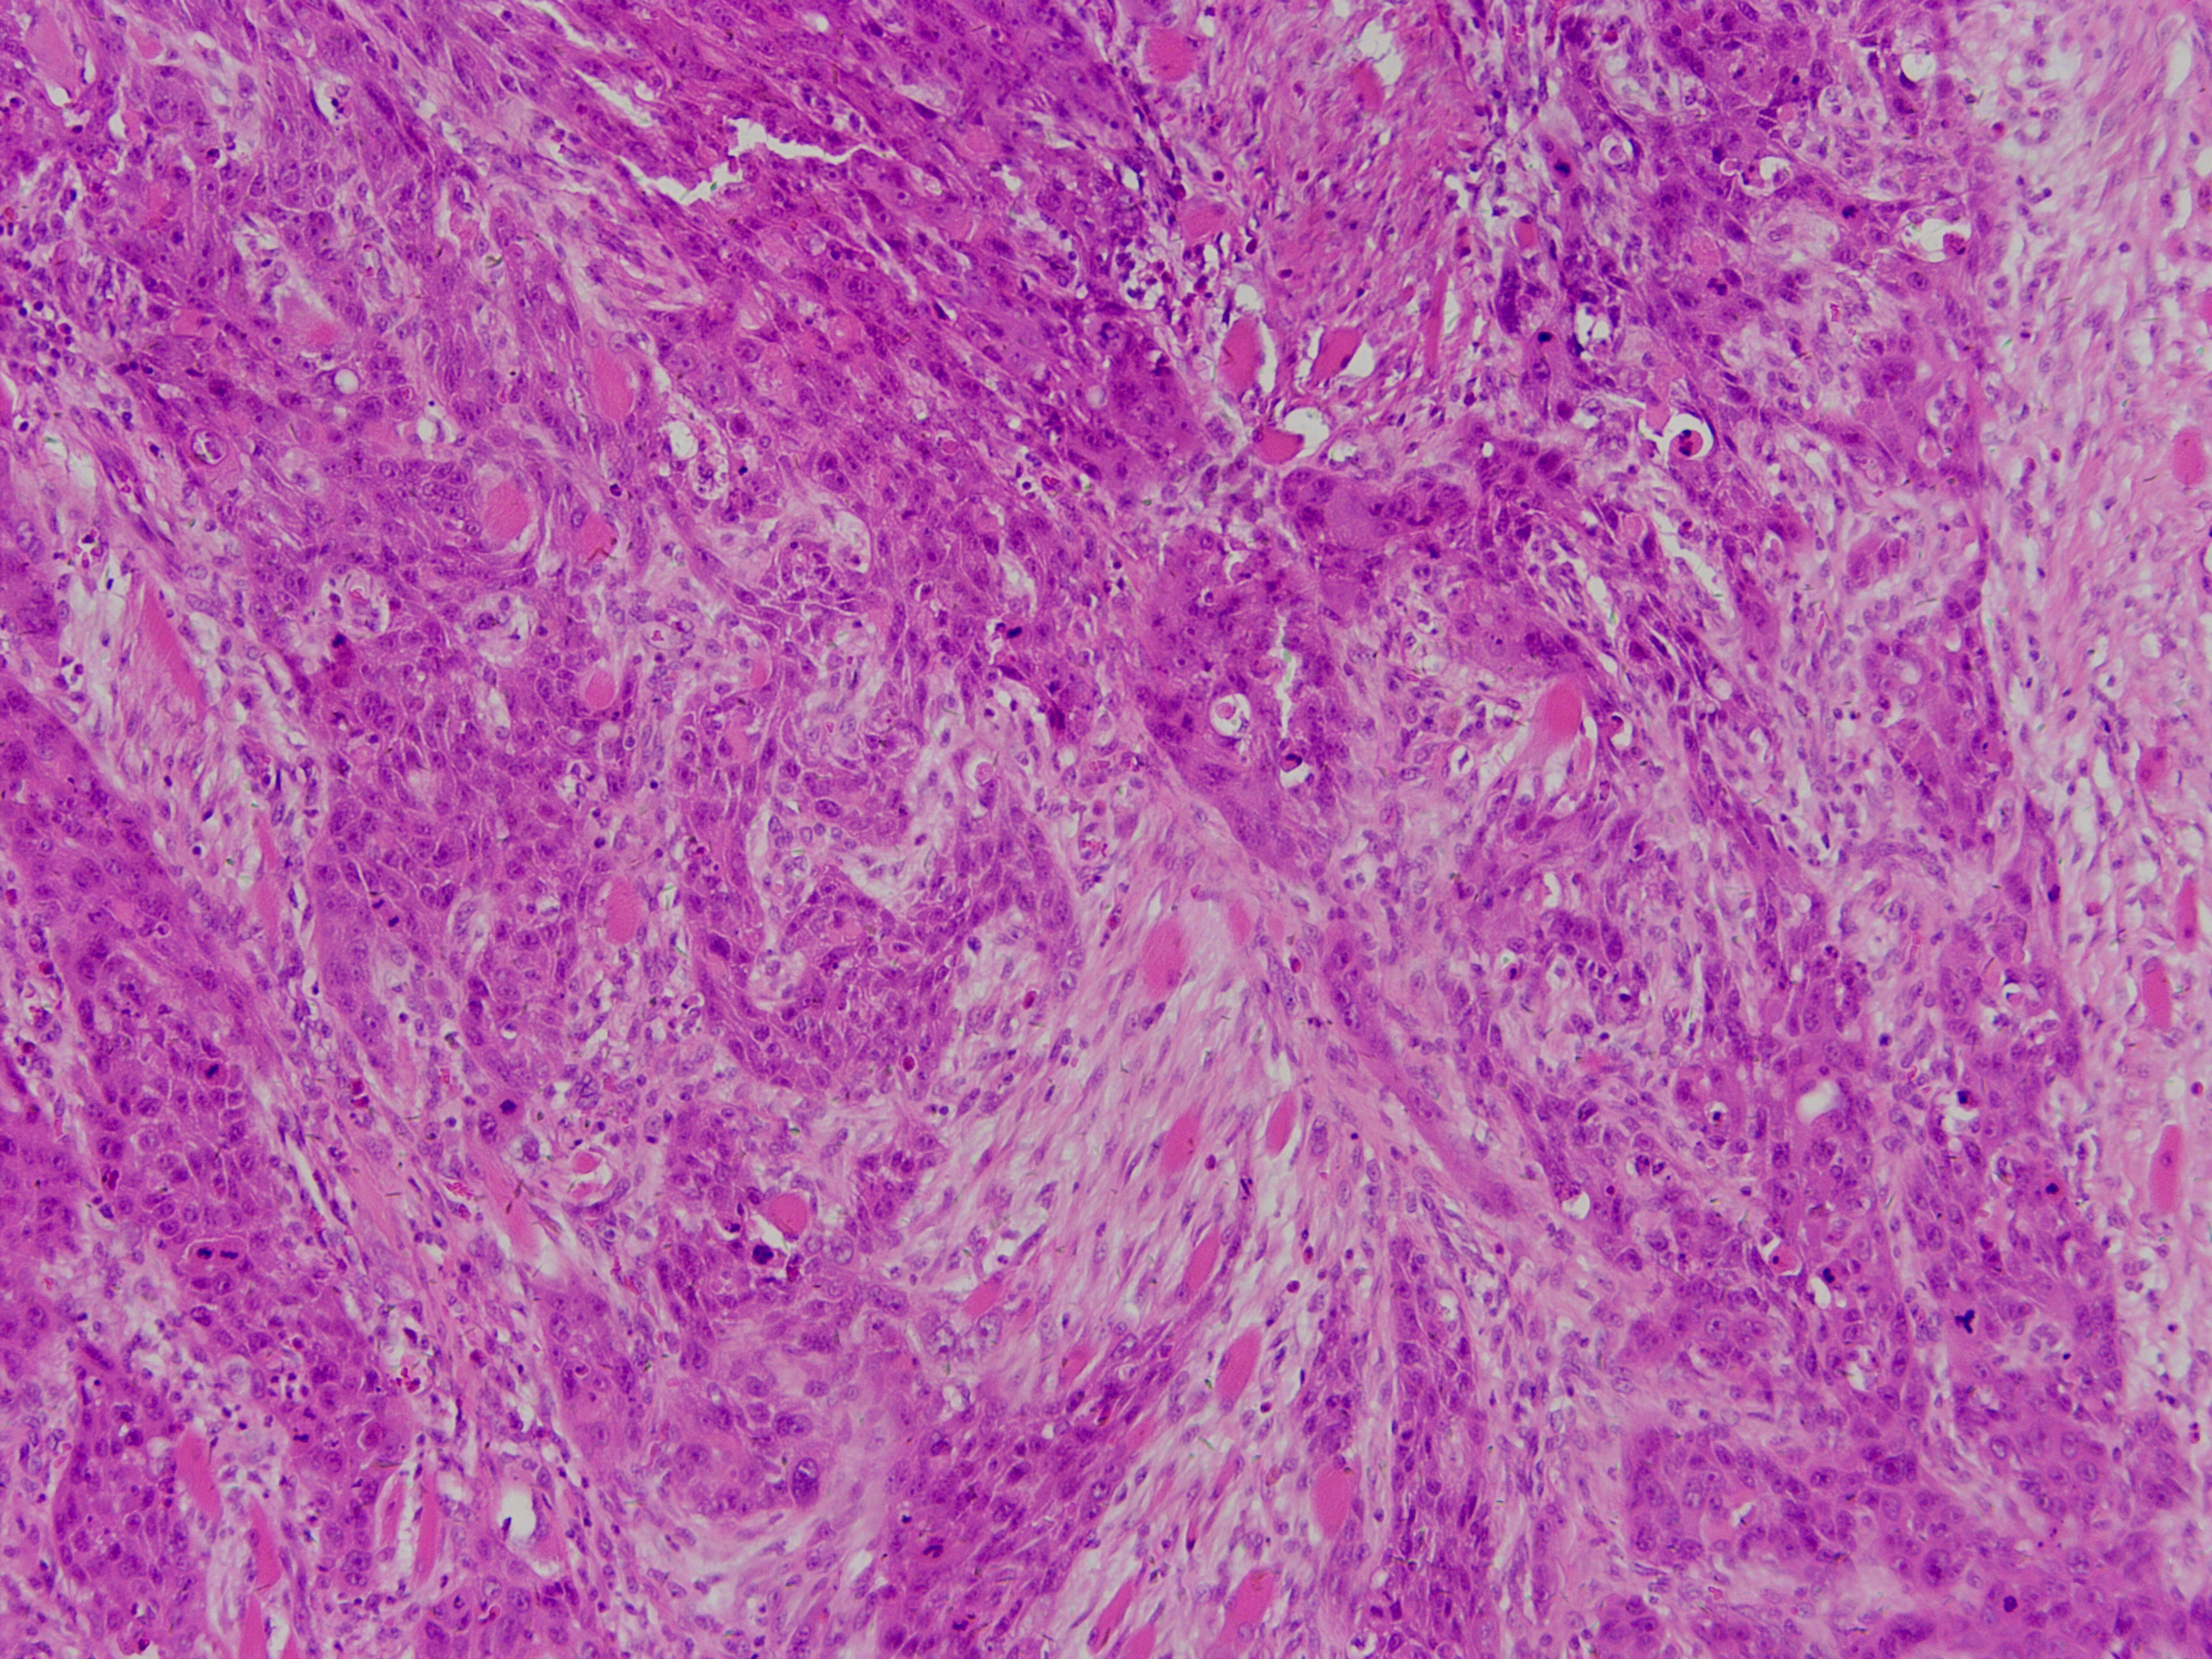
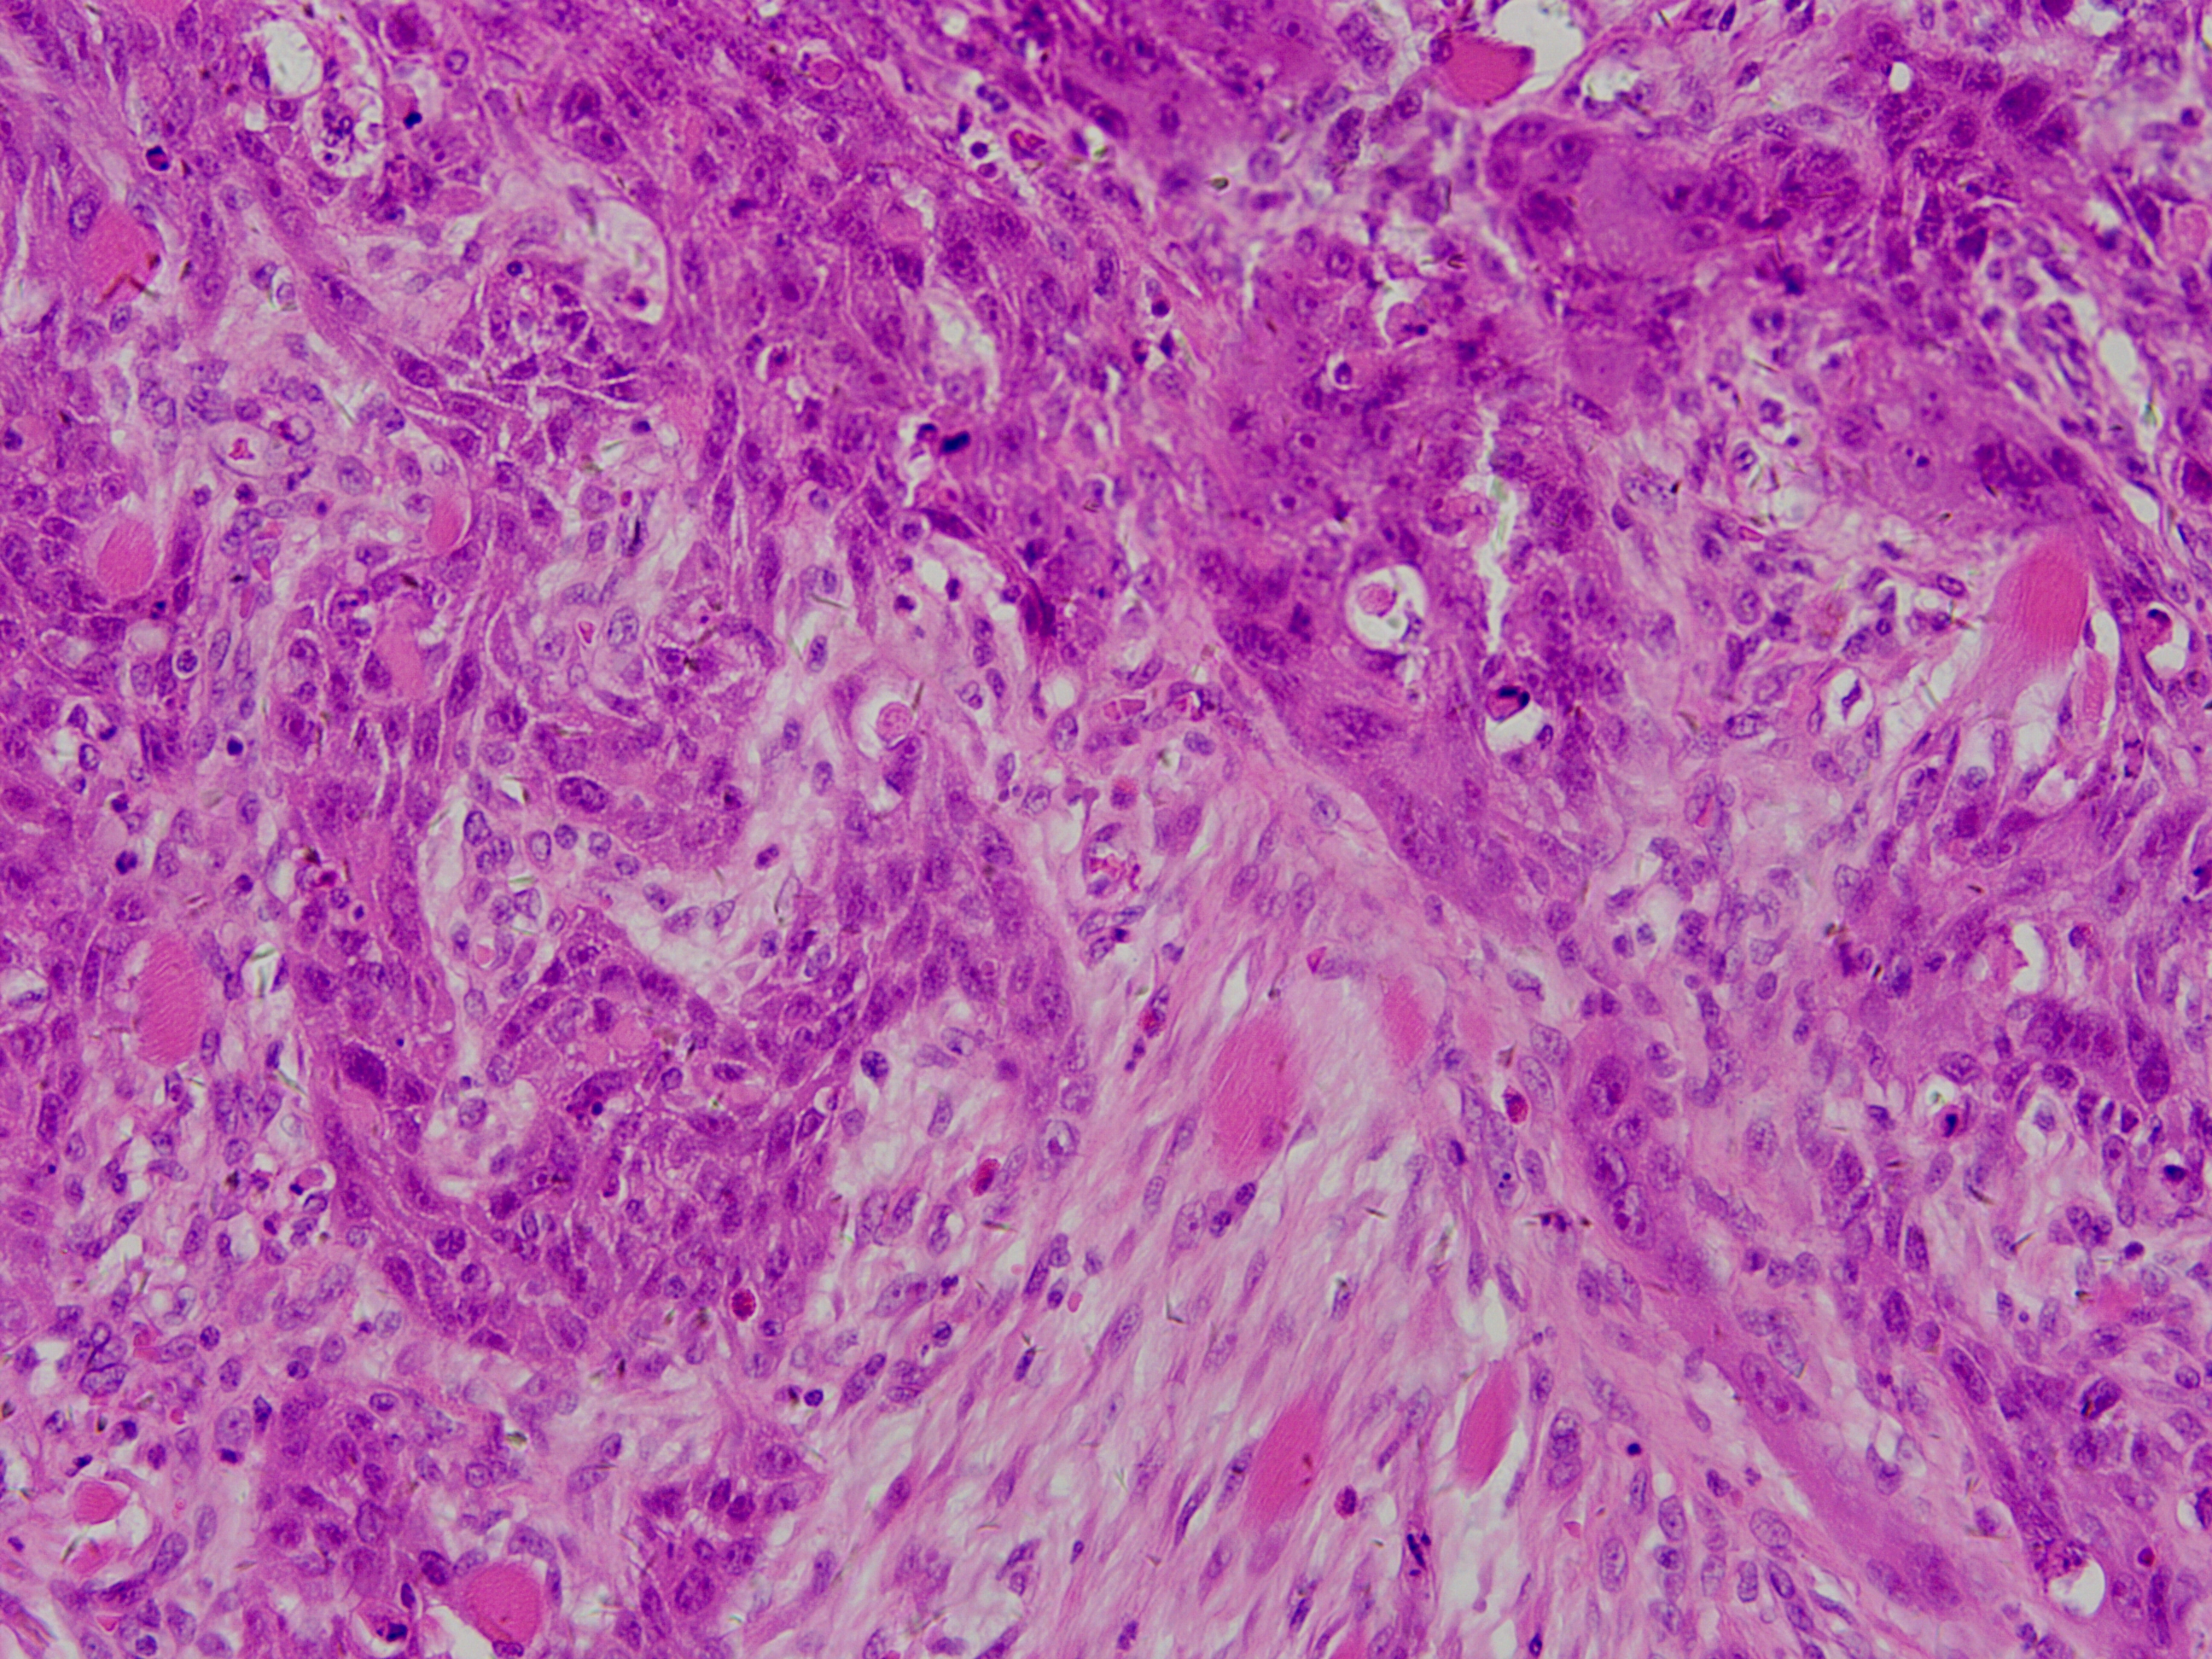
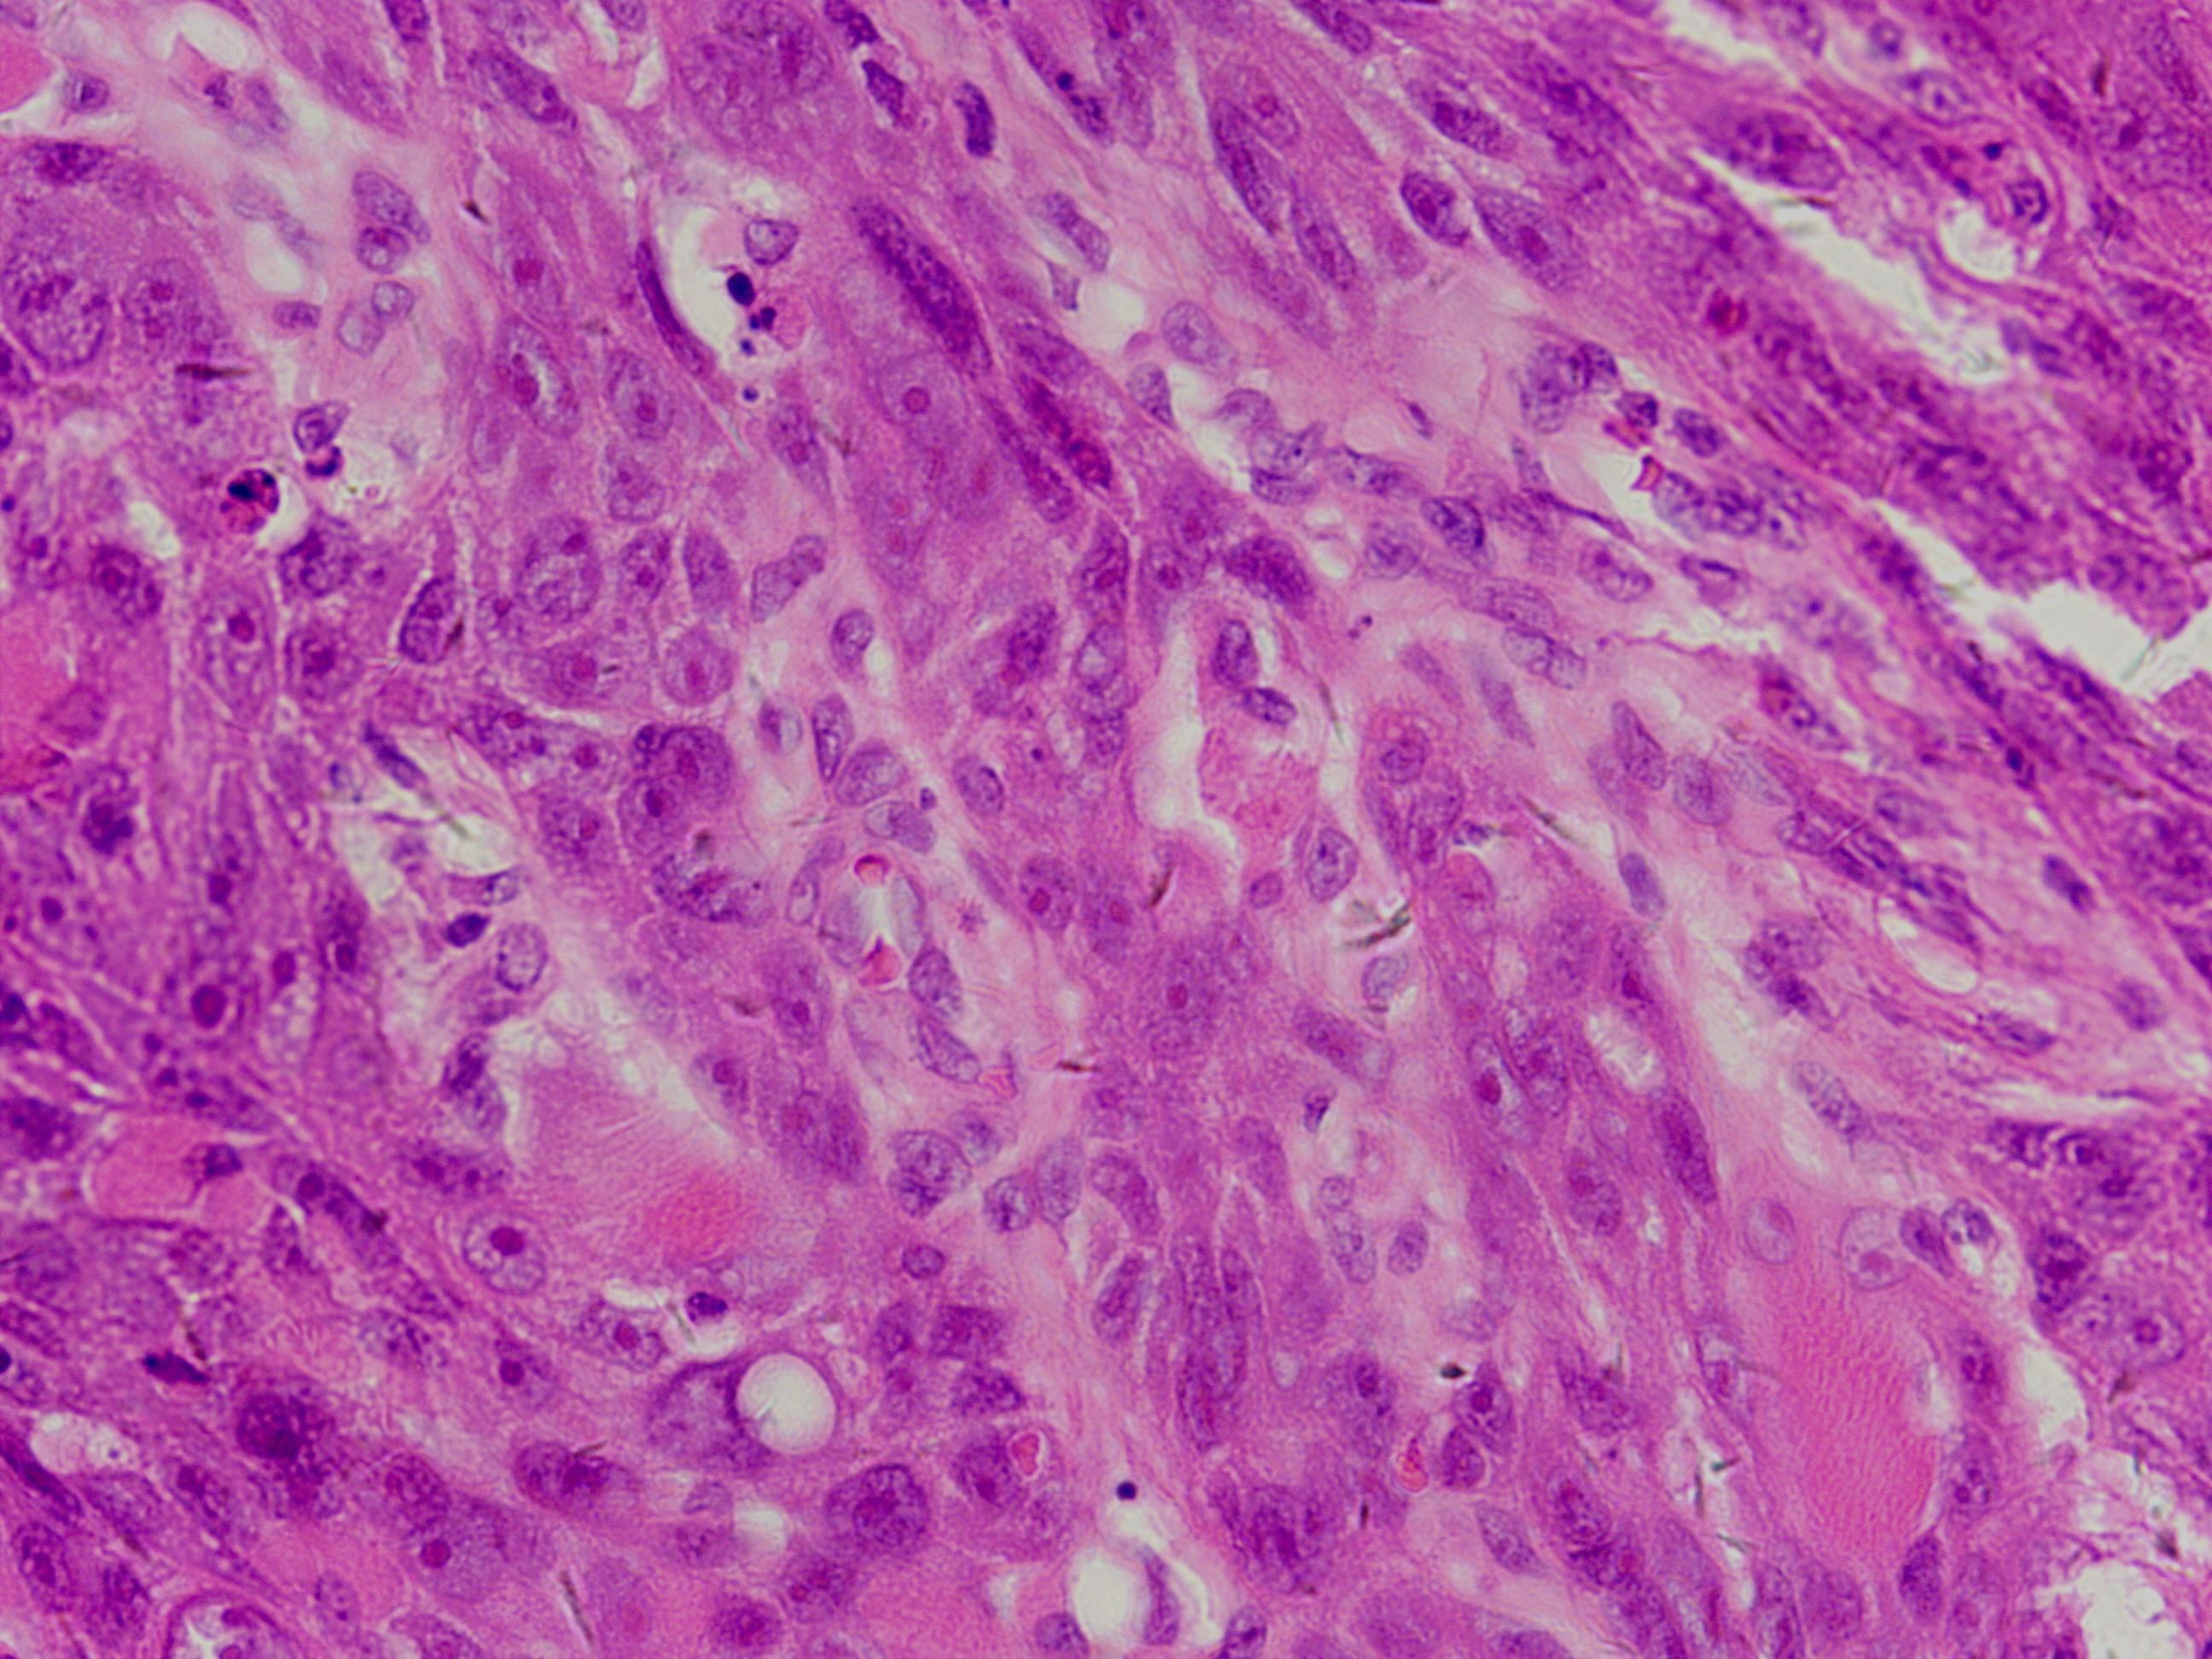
H&E section from the tongue showing the central part of the tumor.
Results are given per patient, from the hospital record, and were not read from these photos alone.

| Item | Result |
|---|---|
| Diagnosis | squamous cell carcinoma |
| Differentiation | moderately differentiated |
| Perineural invasion | not noted |
| Vascular invasion | not noted |
| Lymph node metastasis | not noted |
| Surgical margin | negative |